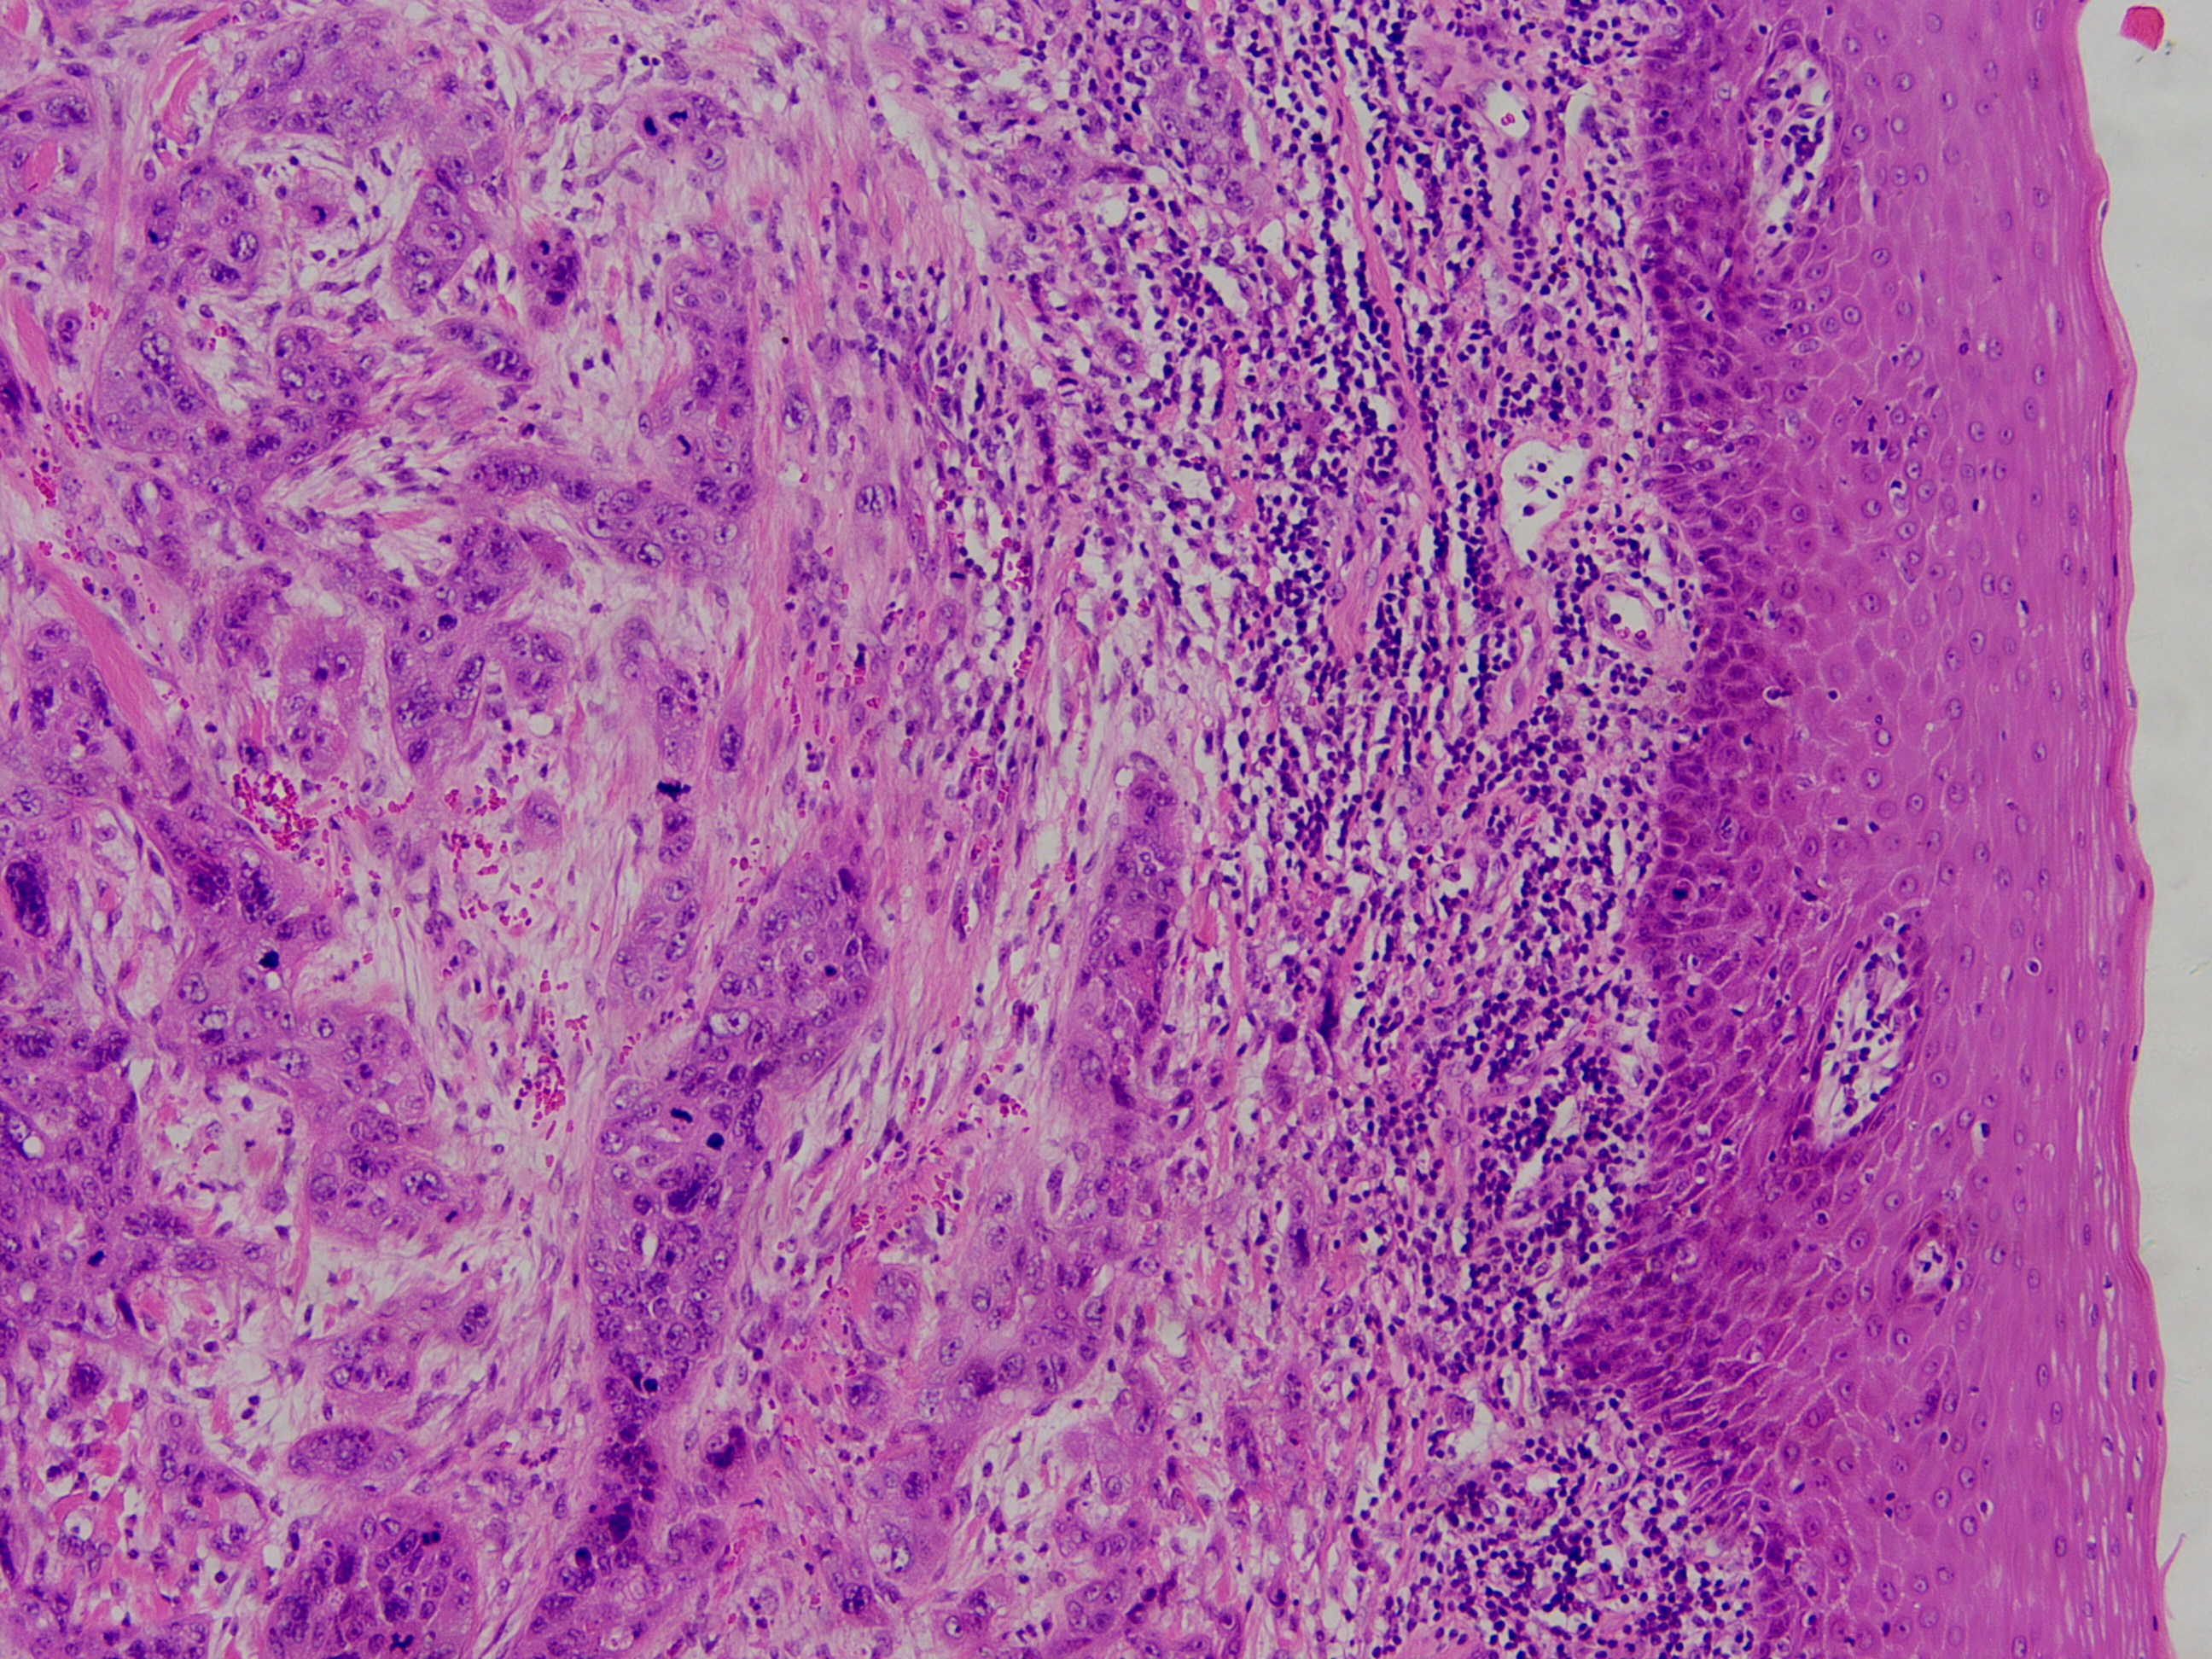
Image 1: H&E stain, original magnification ×100.
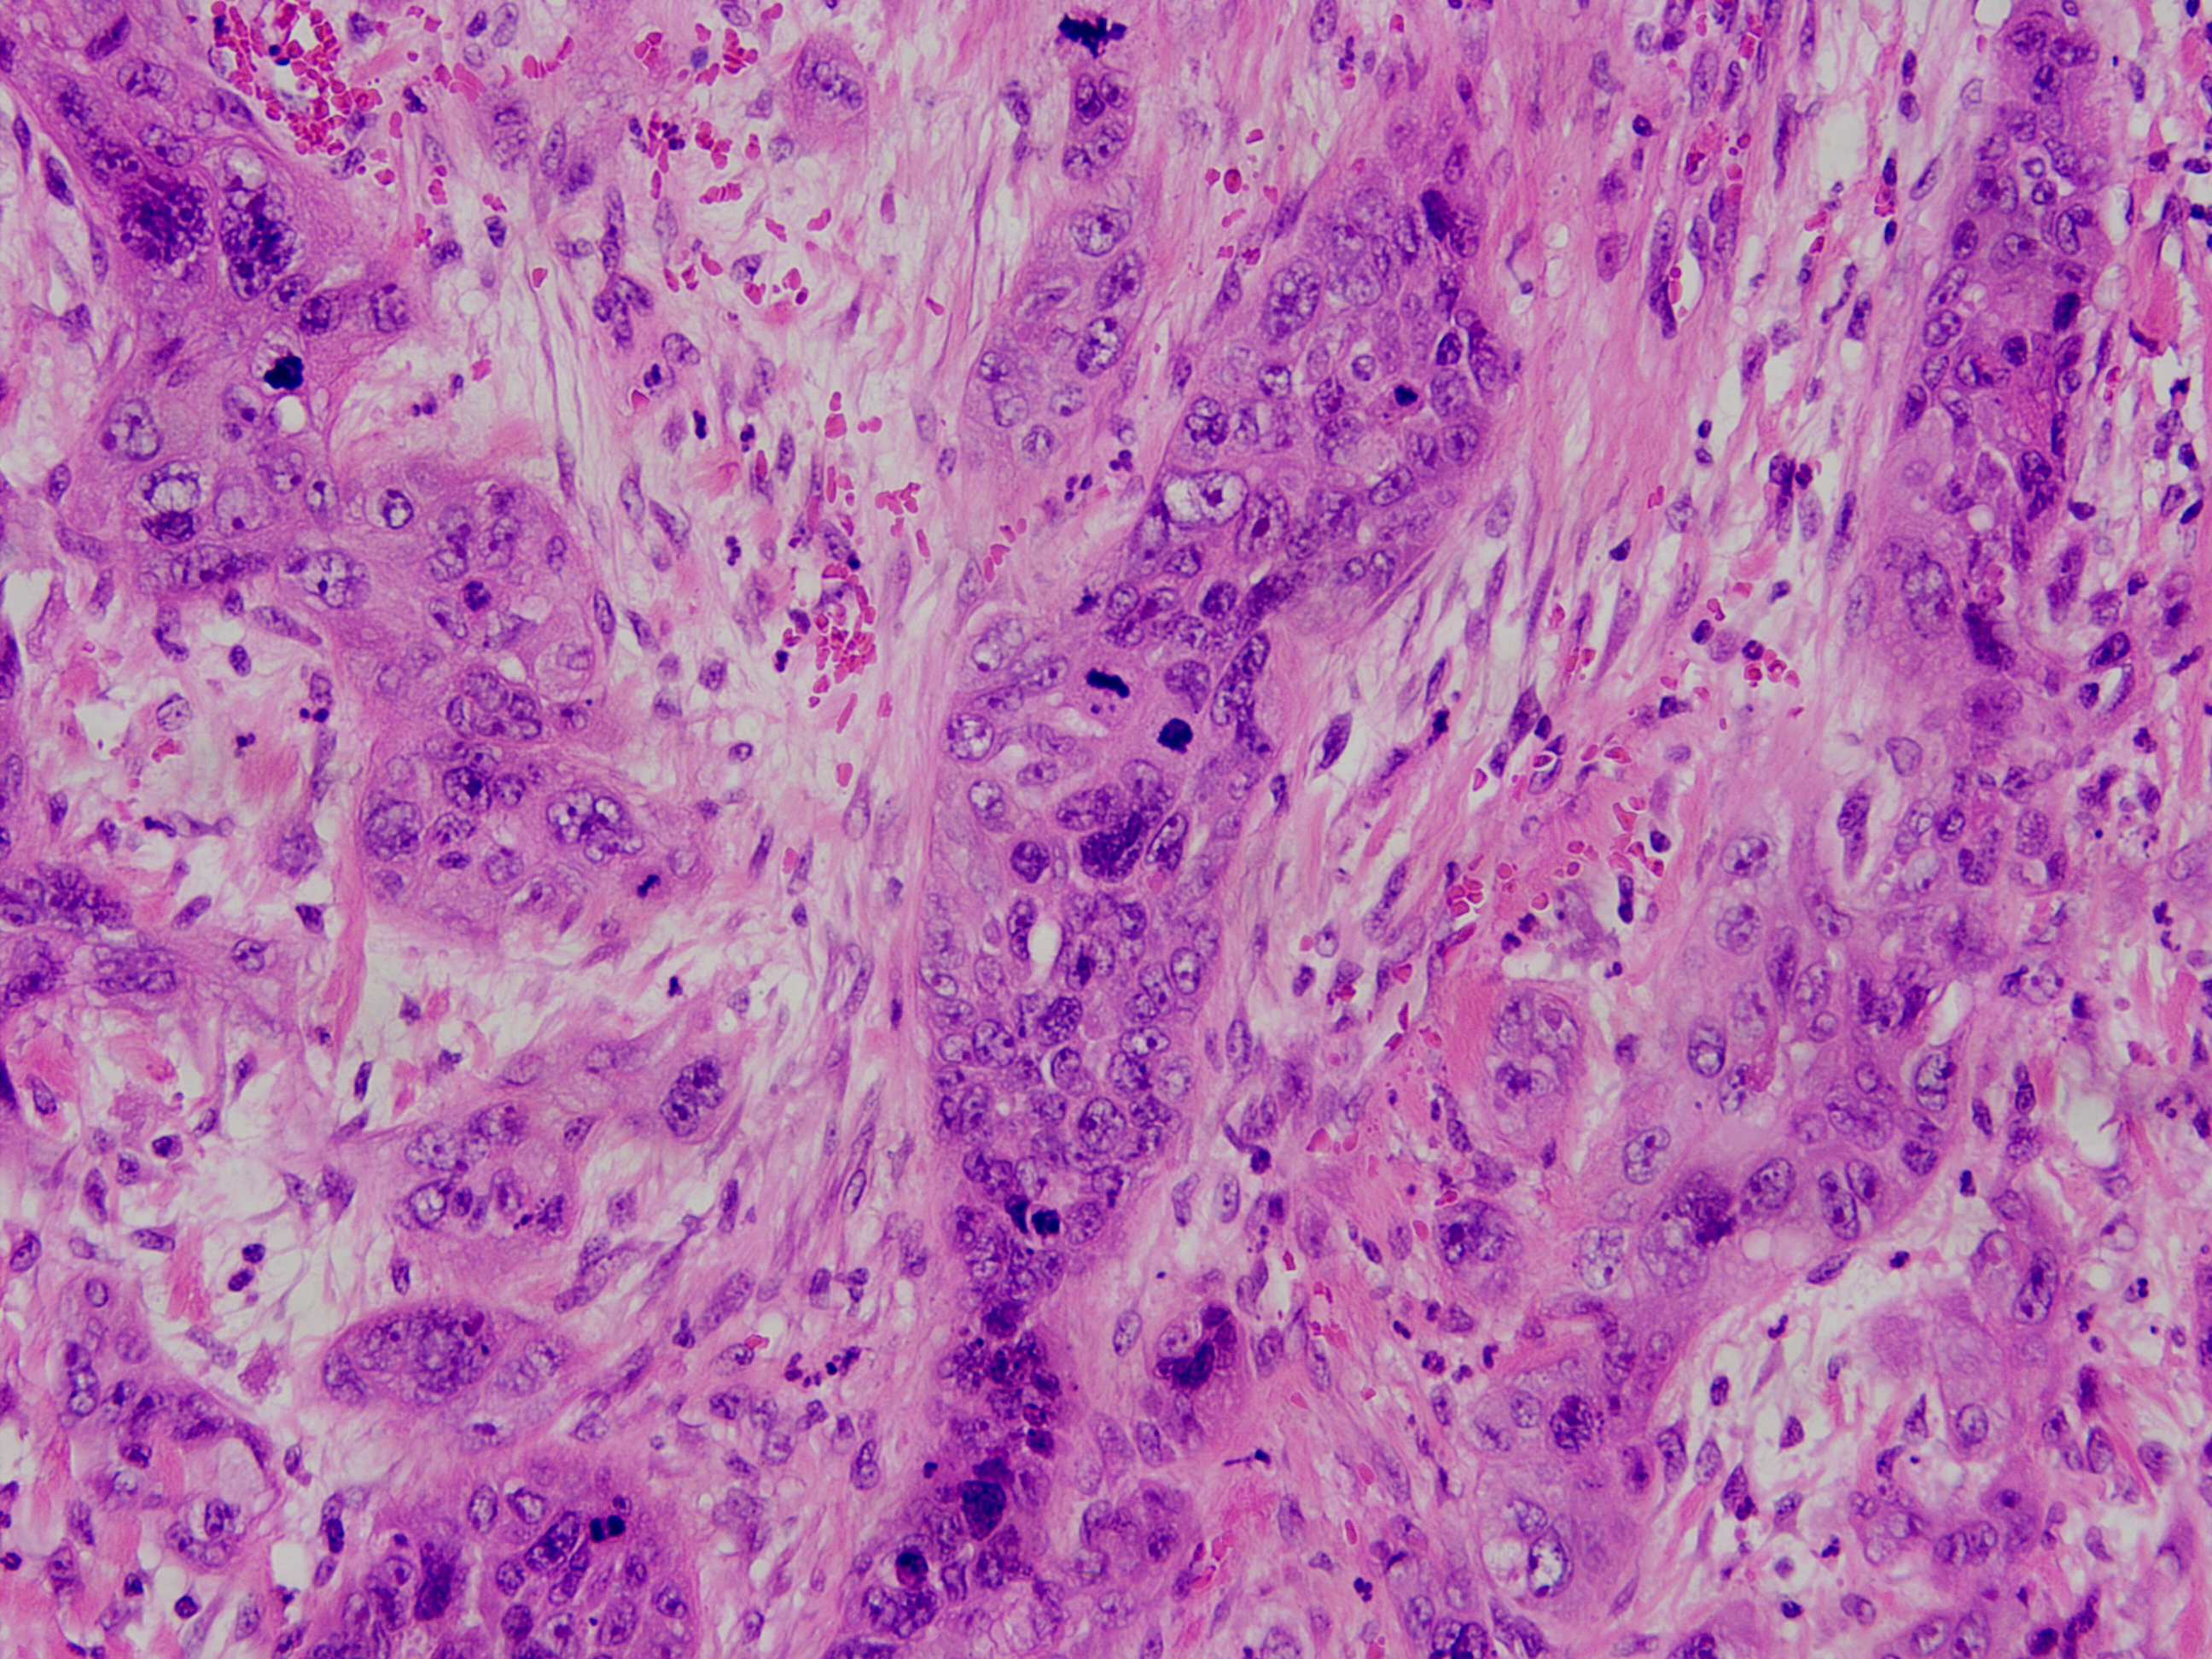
Image 2: H&E stain, original magnification ×200.
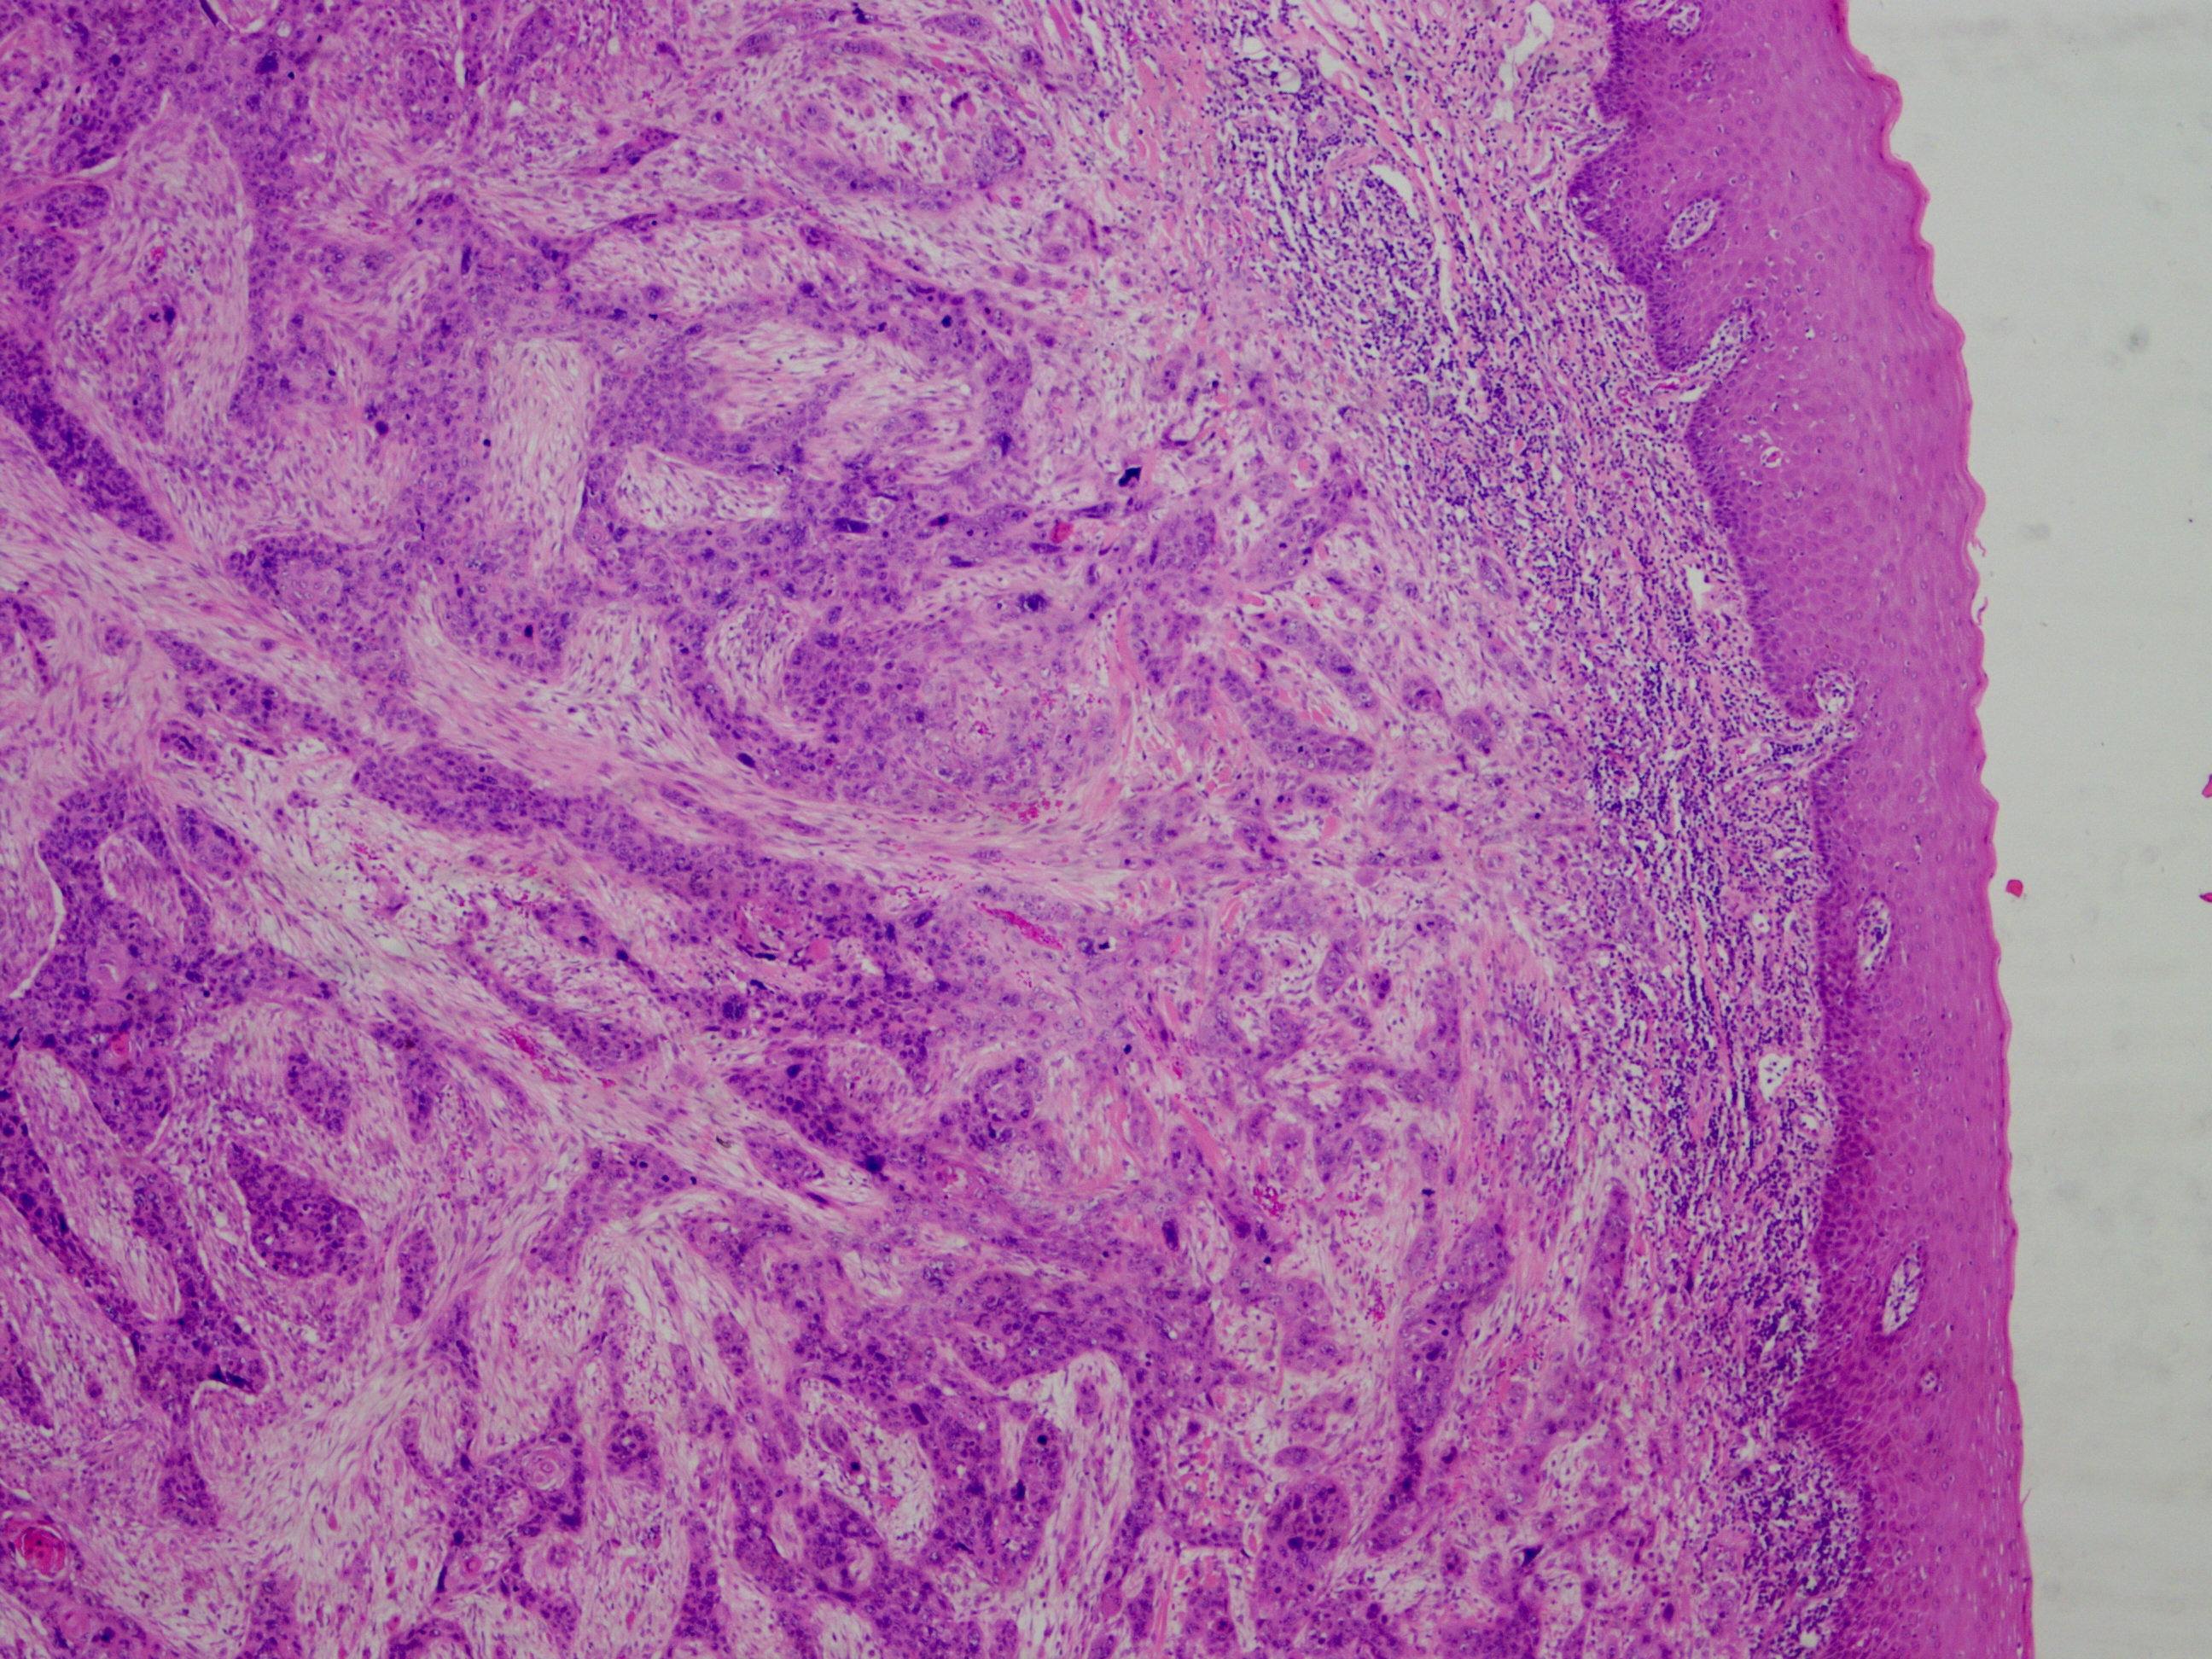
Image 3: H&E stain, original magnification ×40.
Paraffin section from the tongue, H&E: three views of one area from the lesion.
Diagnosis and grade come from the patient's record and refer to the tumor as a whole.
Diagnosis: oral squamous cell carcinoma
Tumor differentiation: poorly differentiated